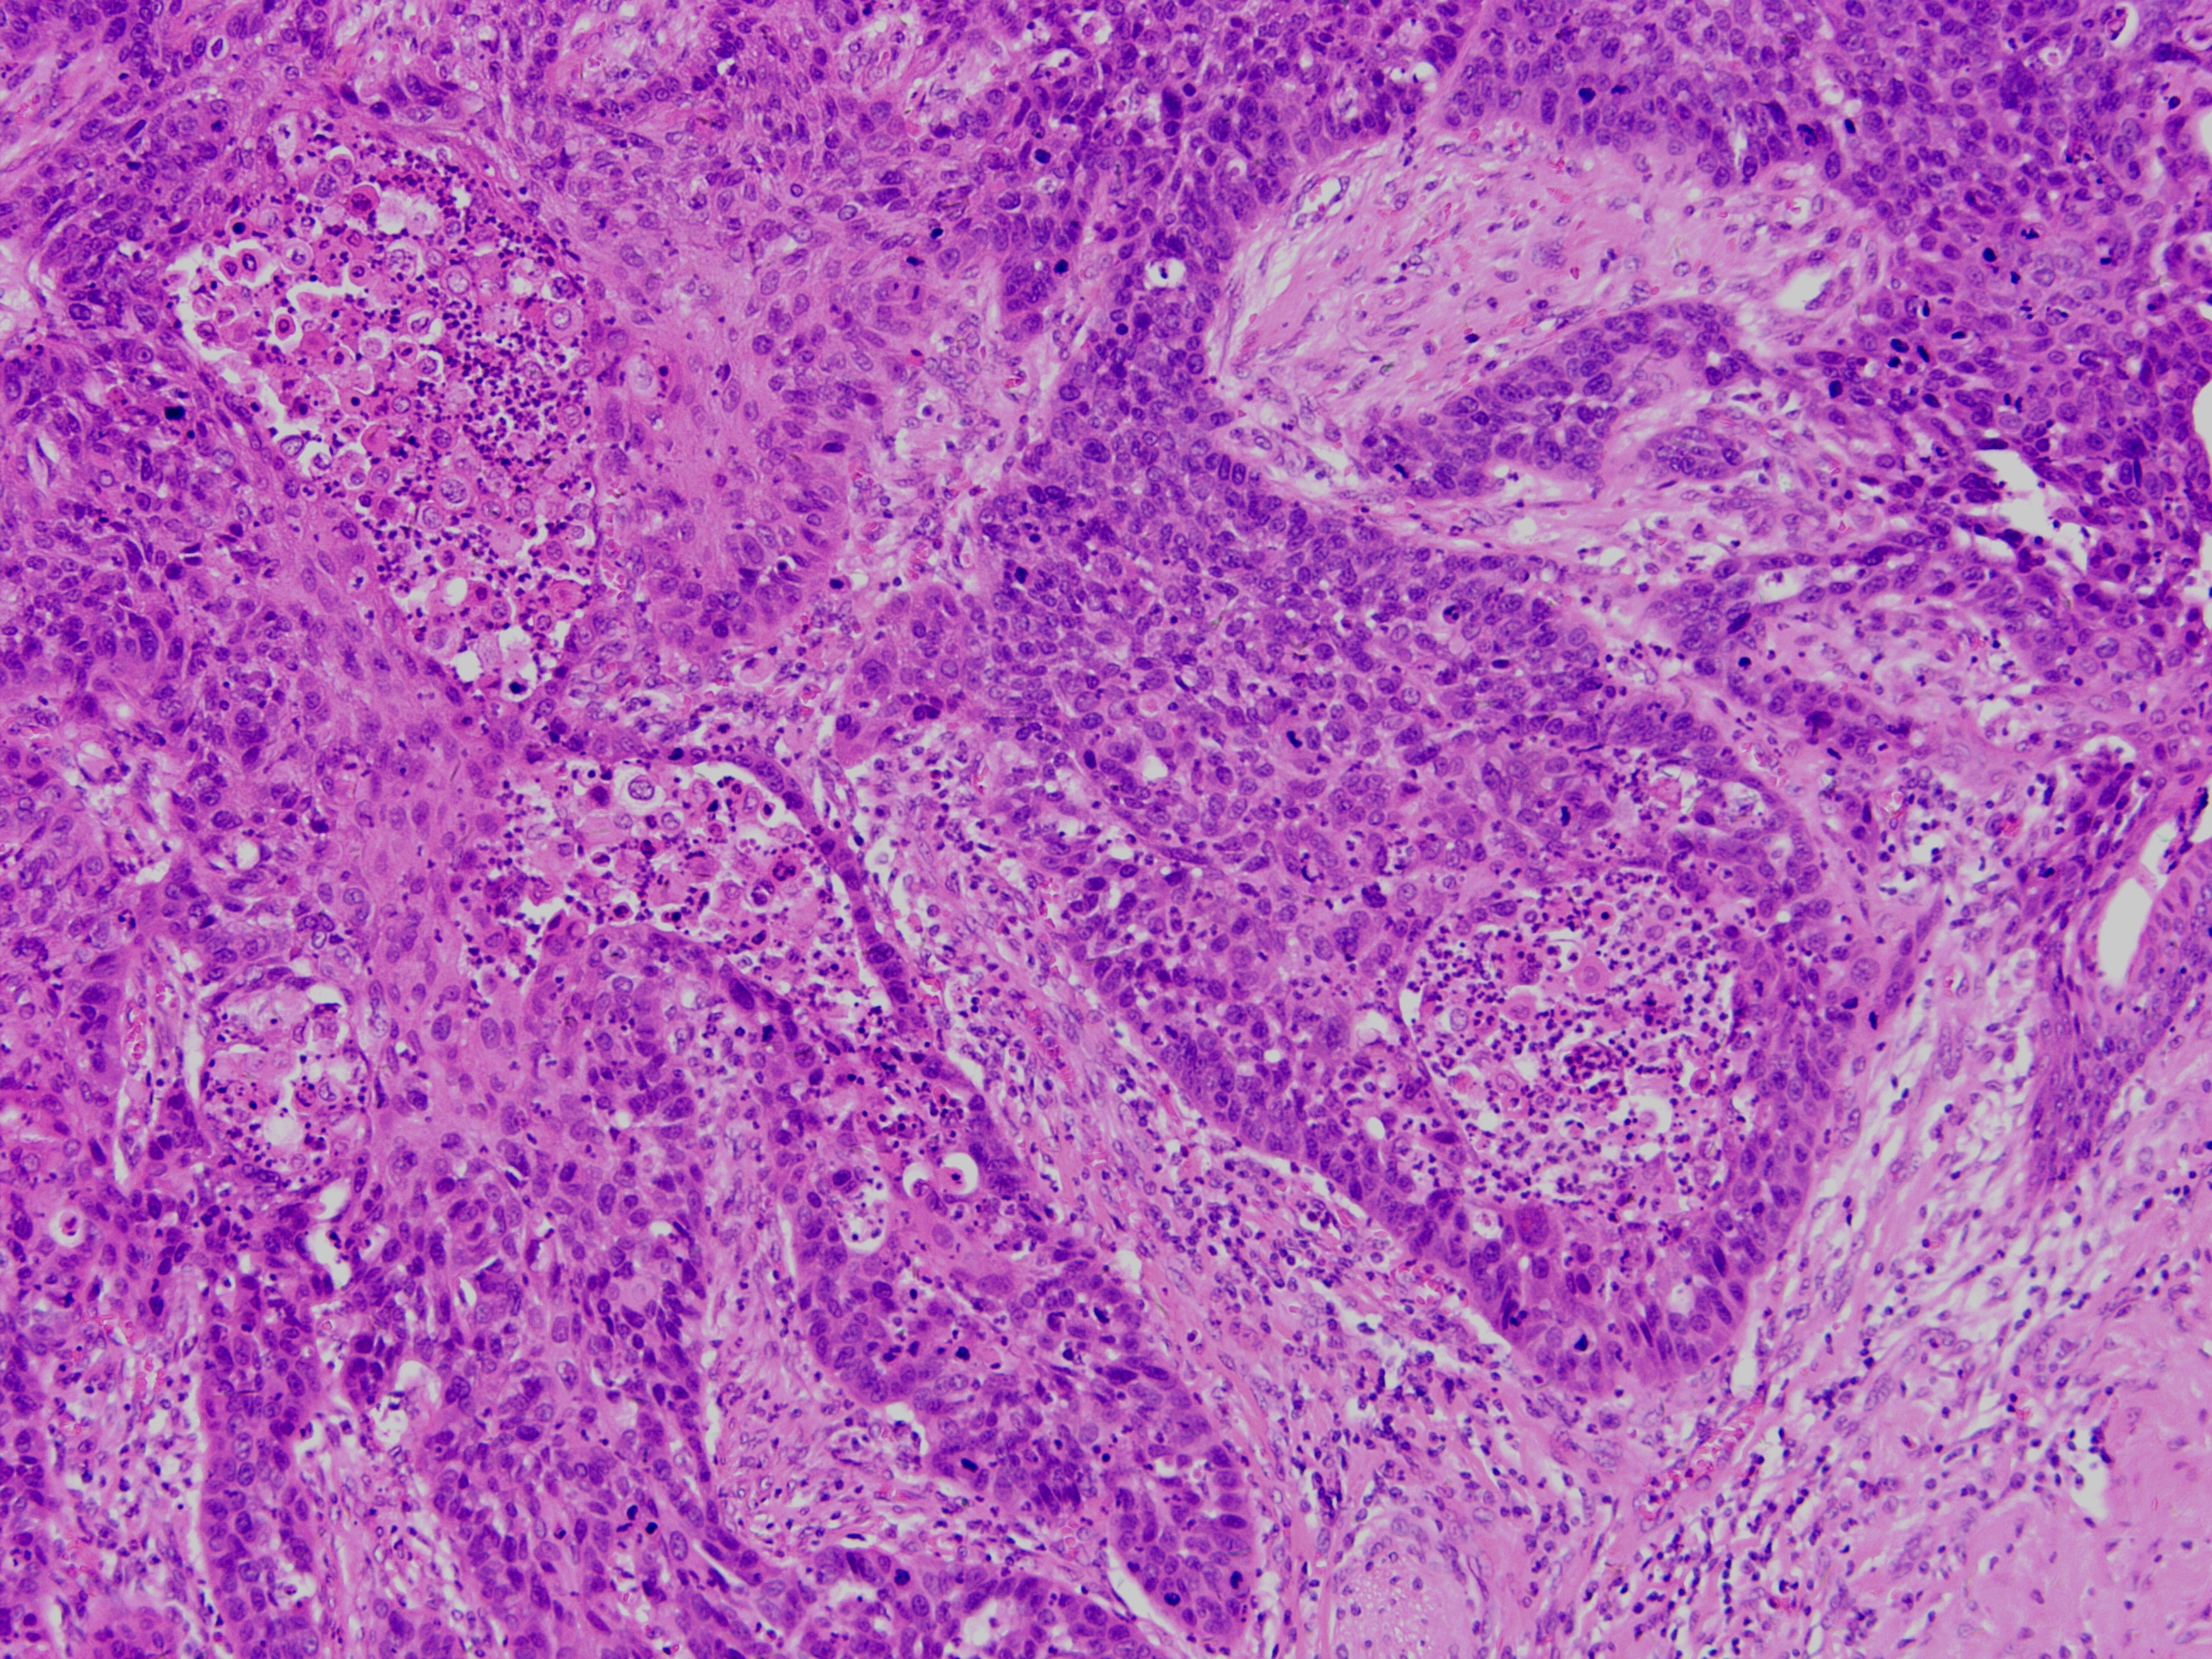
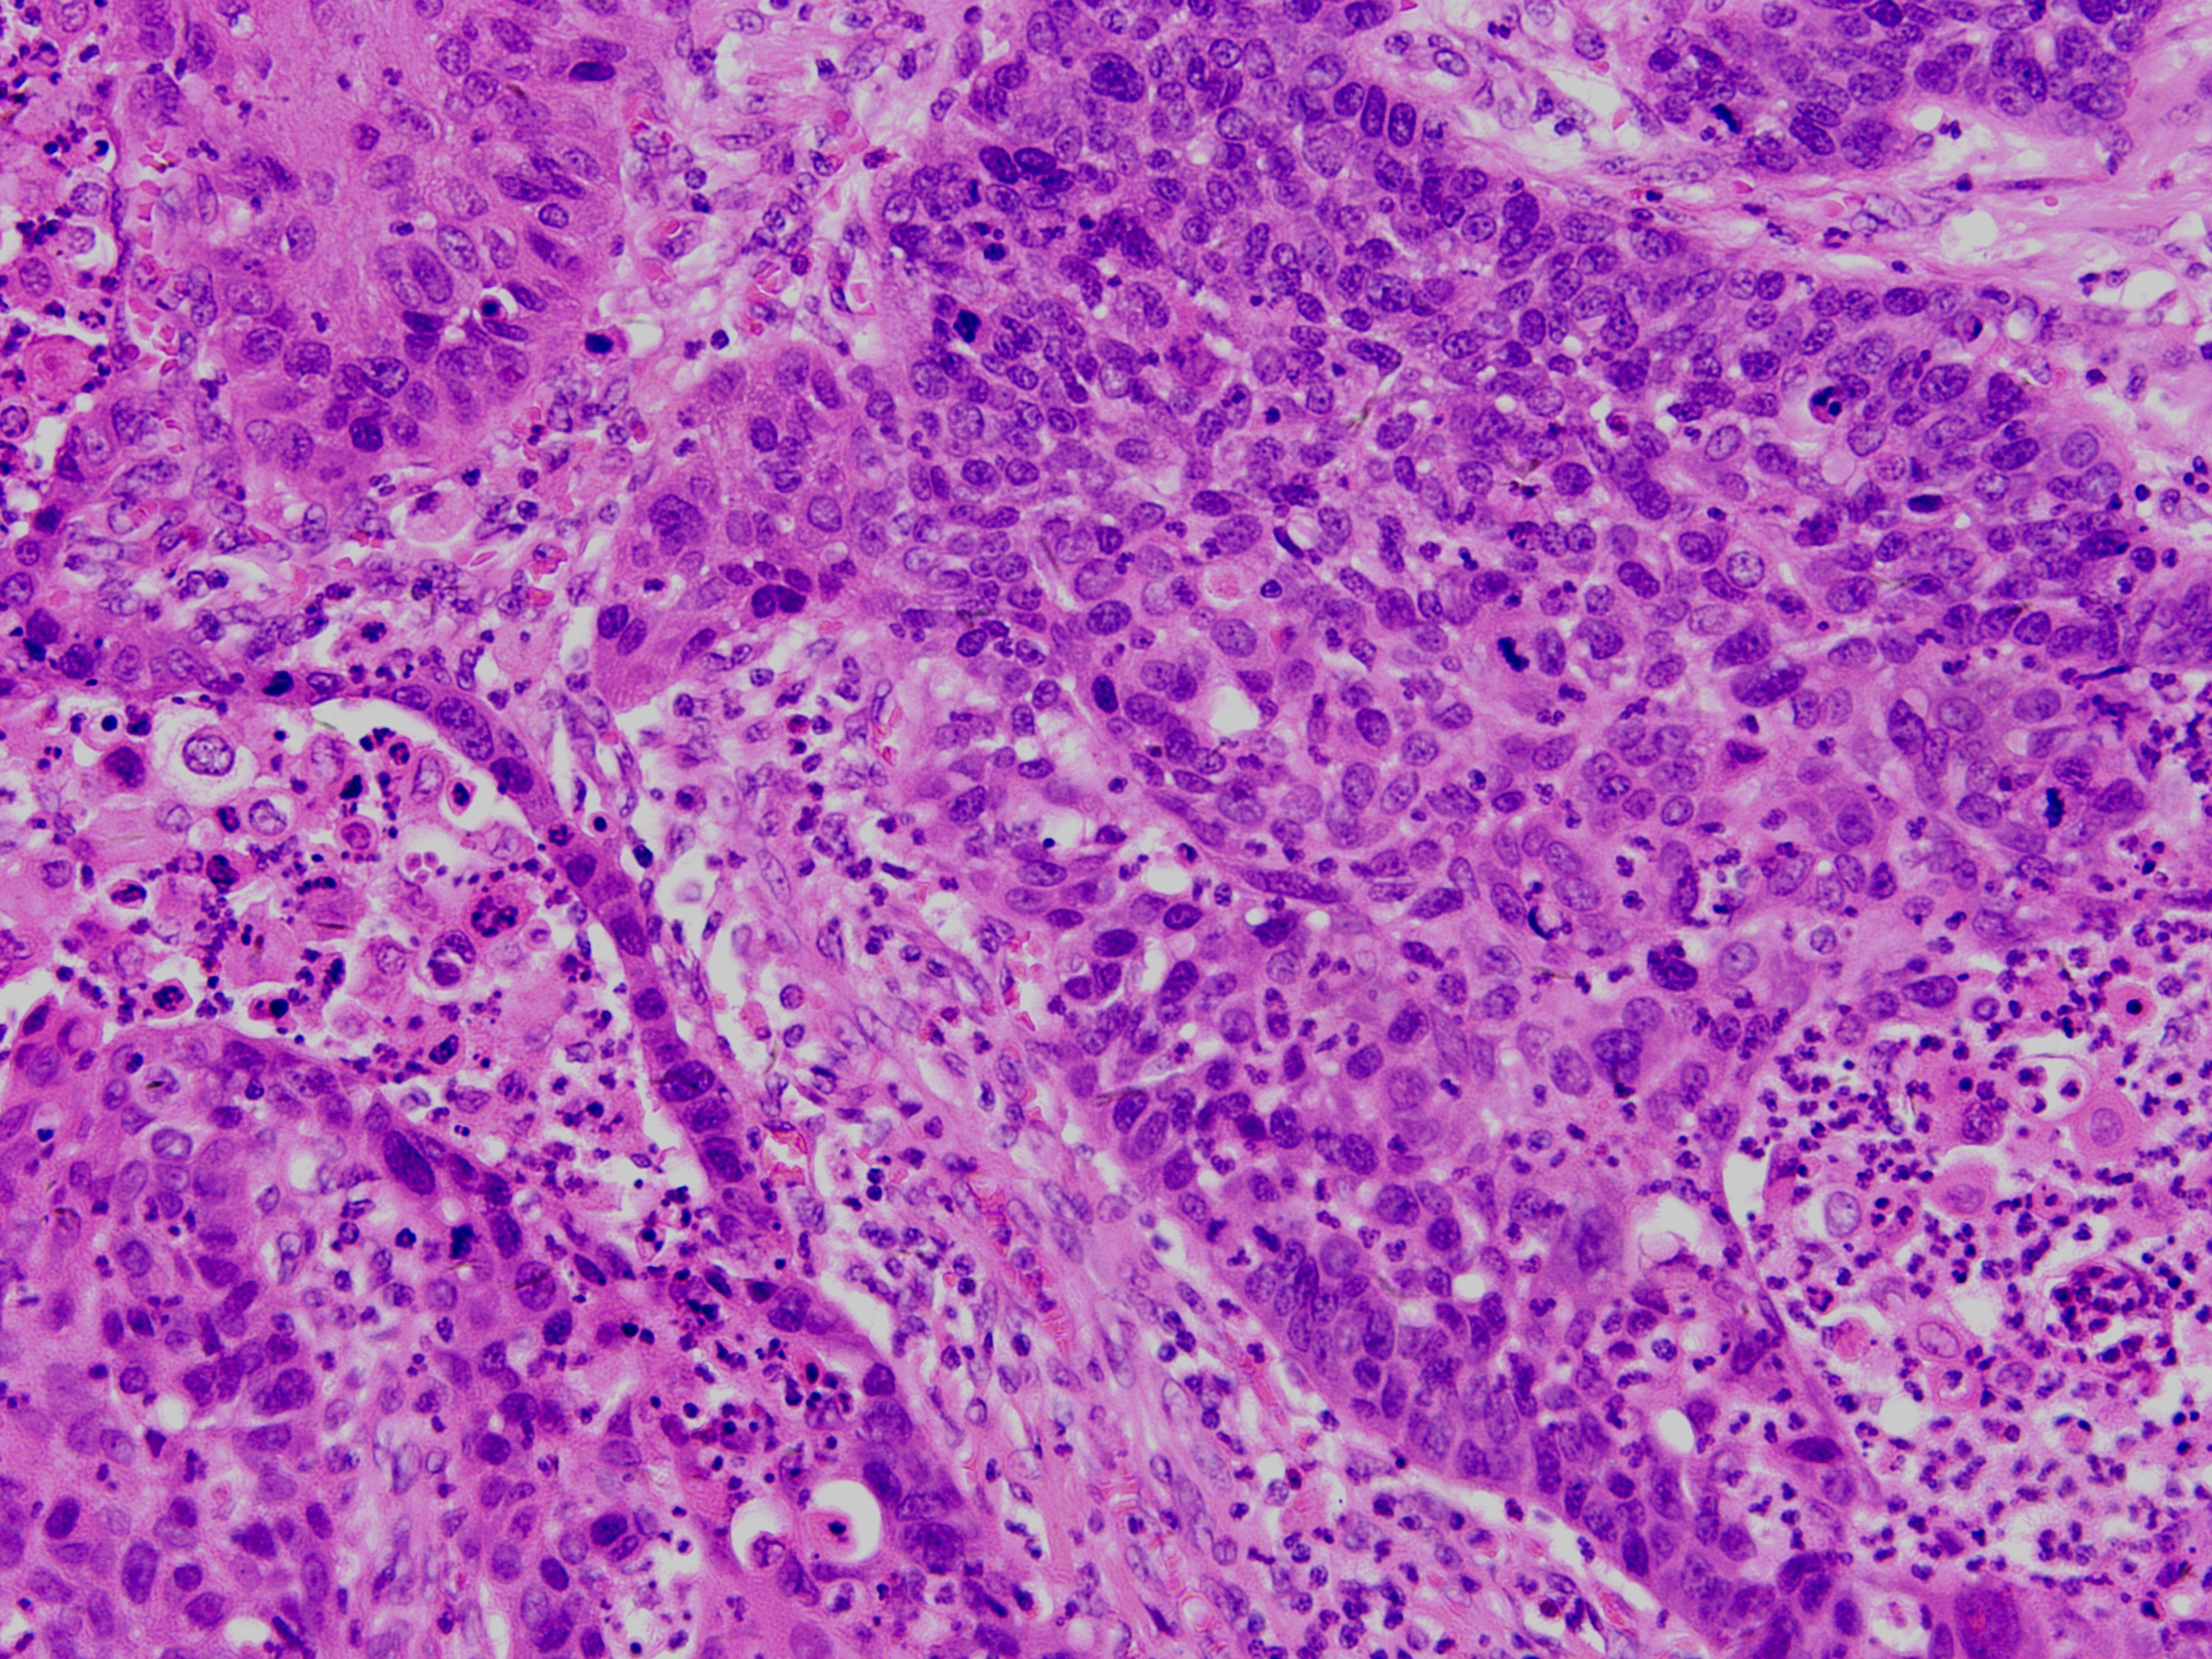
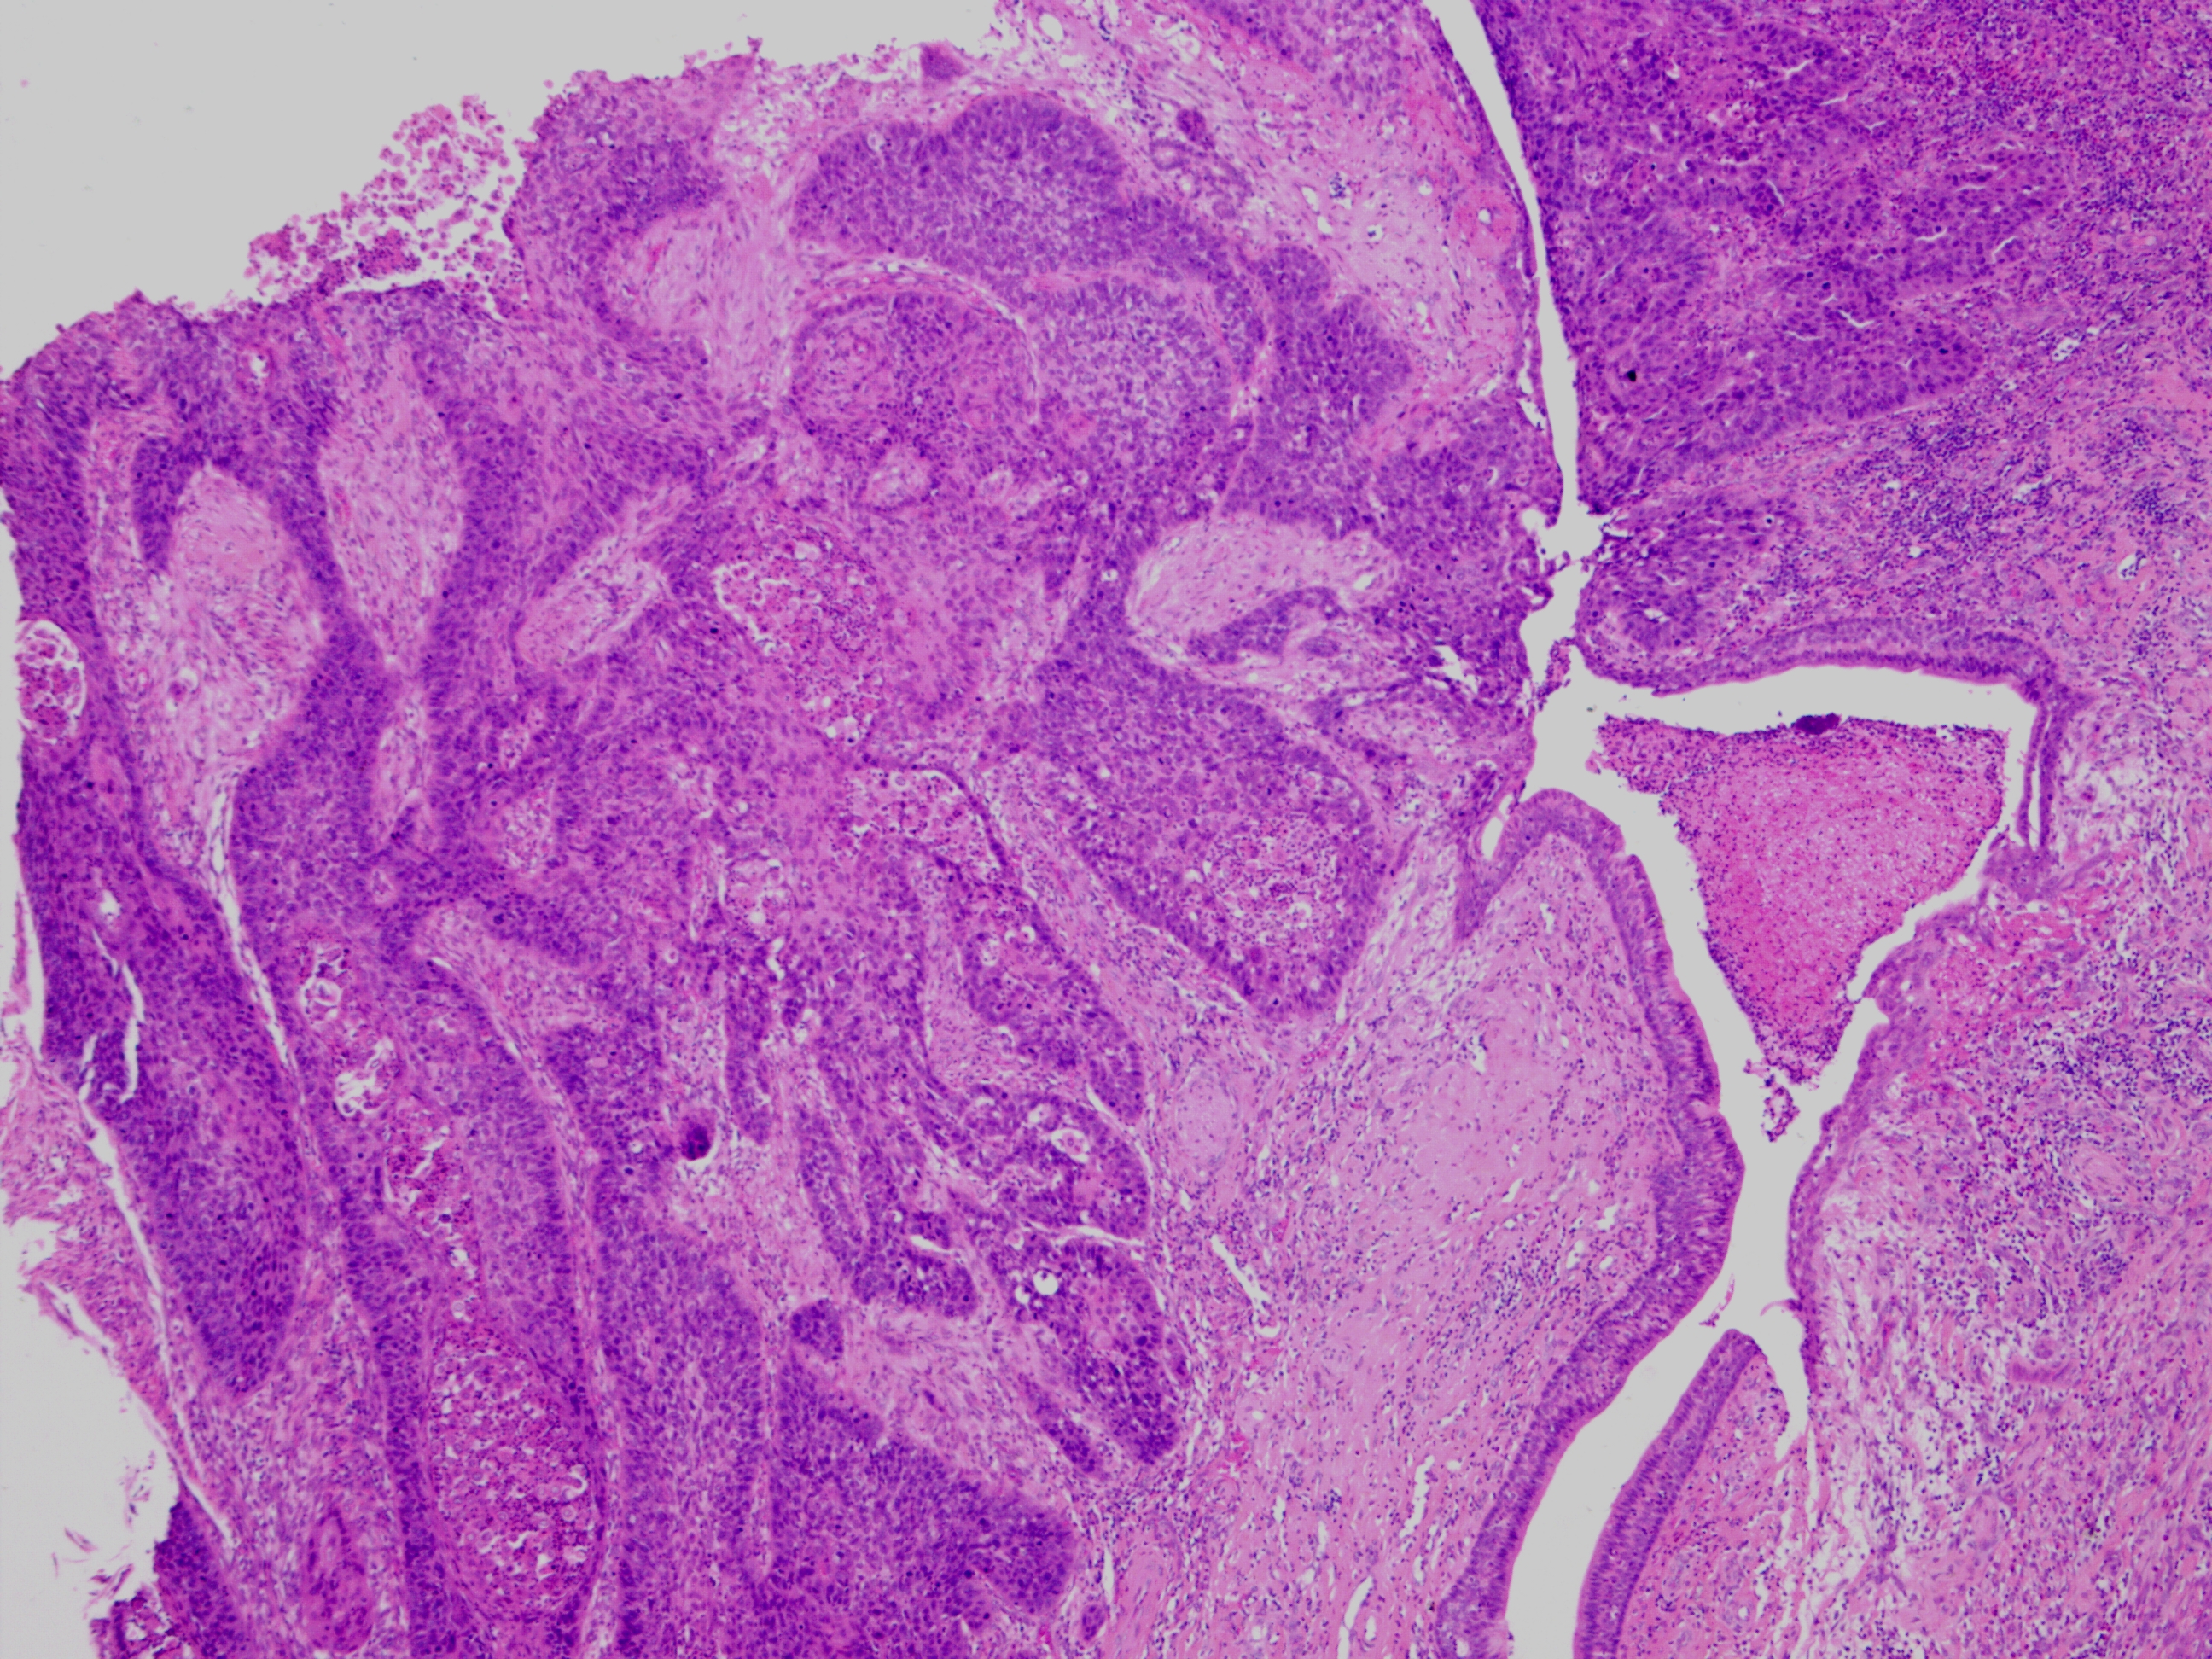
H&E section from the inner cheek showing the tumor with objectives of 10×, 20× and 4×, in that order.
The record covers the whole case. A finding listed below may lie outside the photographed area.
Pathology gave a diagnosis of moderately differentiated oral squamous cell carcinoma. The patient's record lists perineural invasion. There is no record of vascular invasion or metastasis to head and neck lymph nodes. The surgical margin was negative.